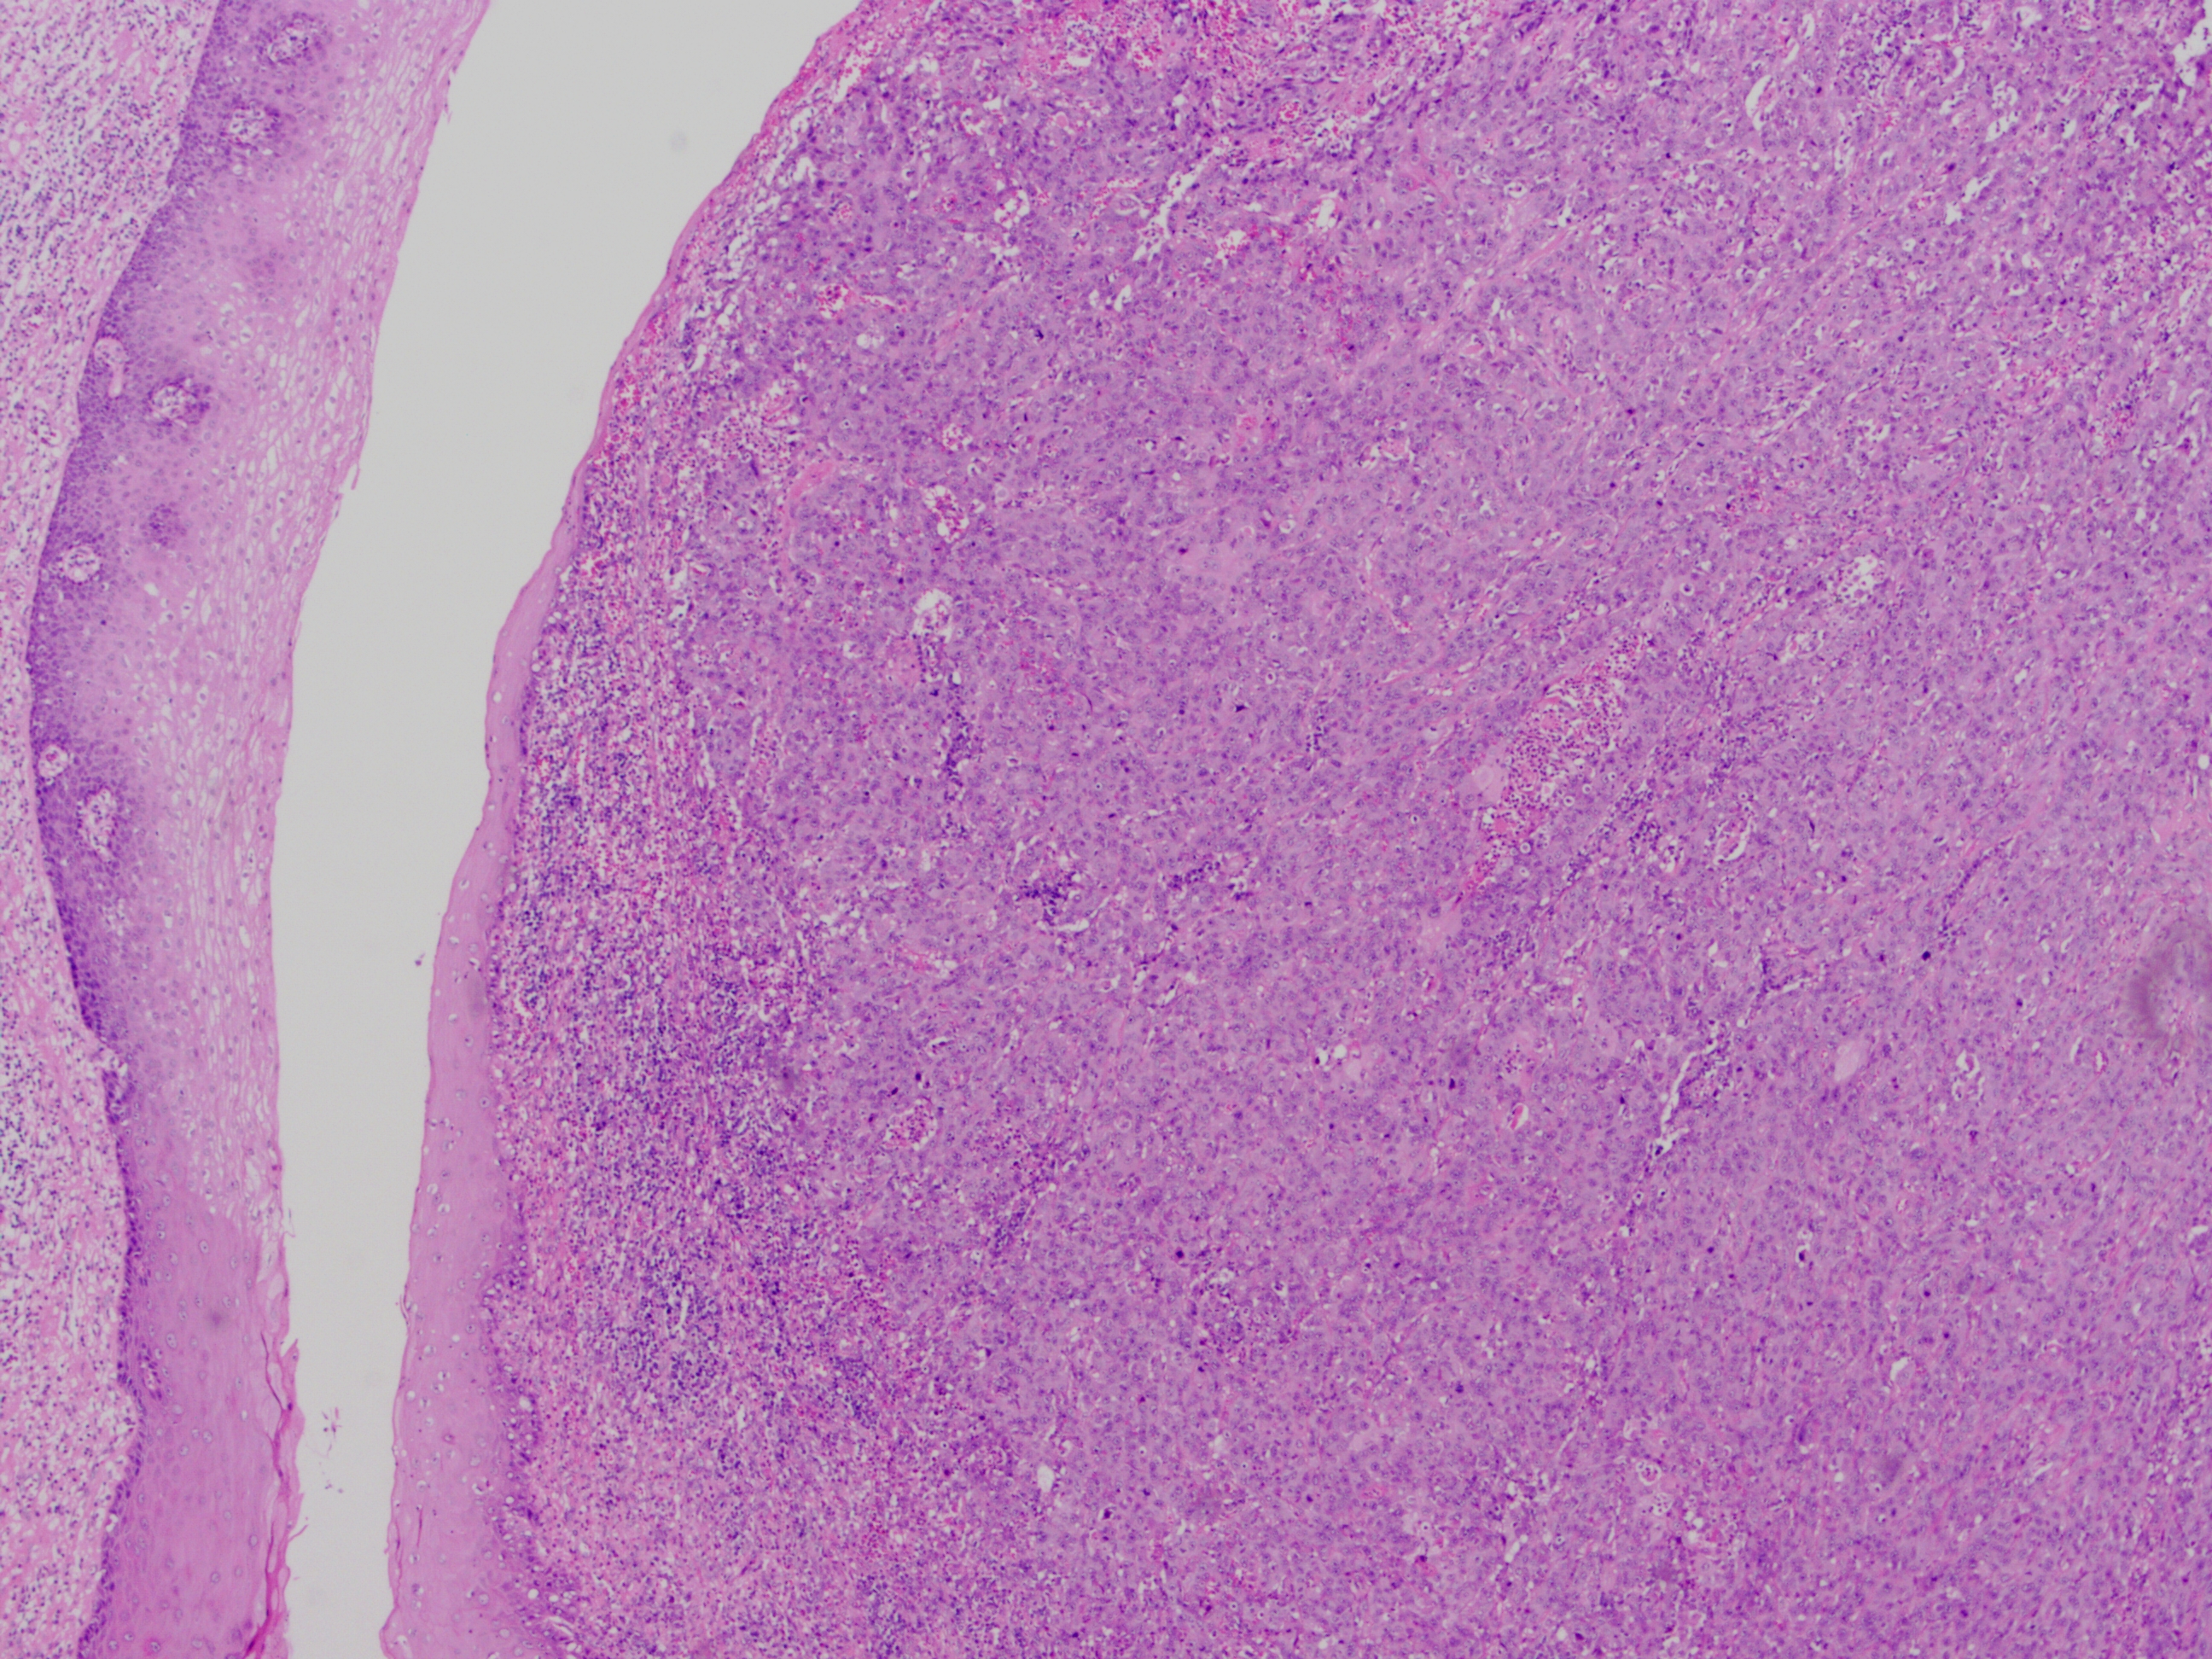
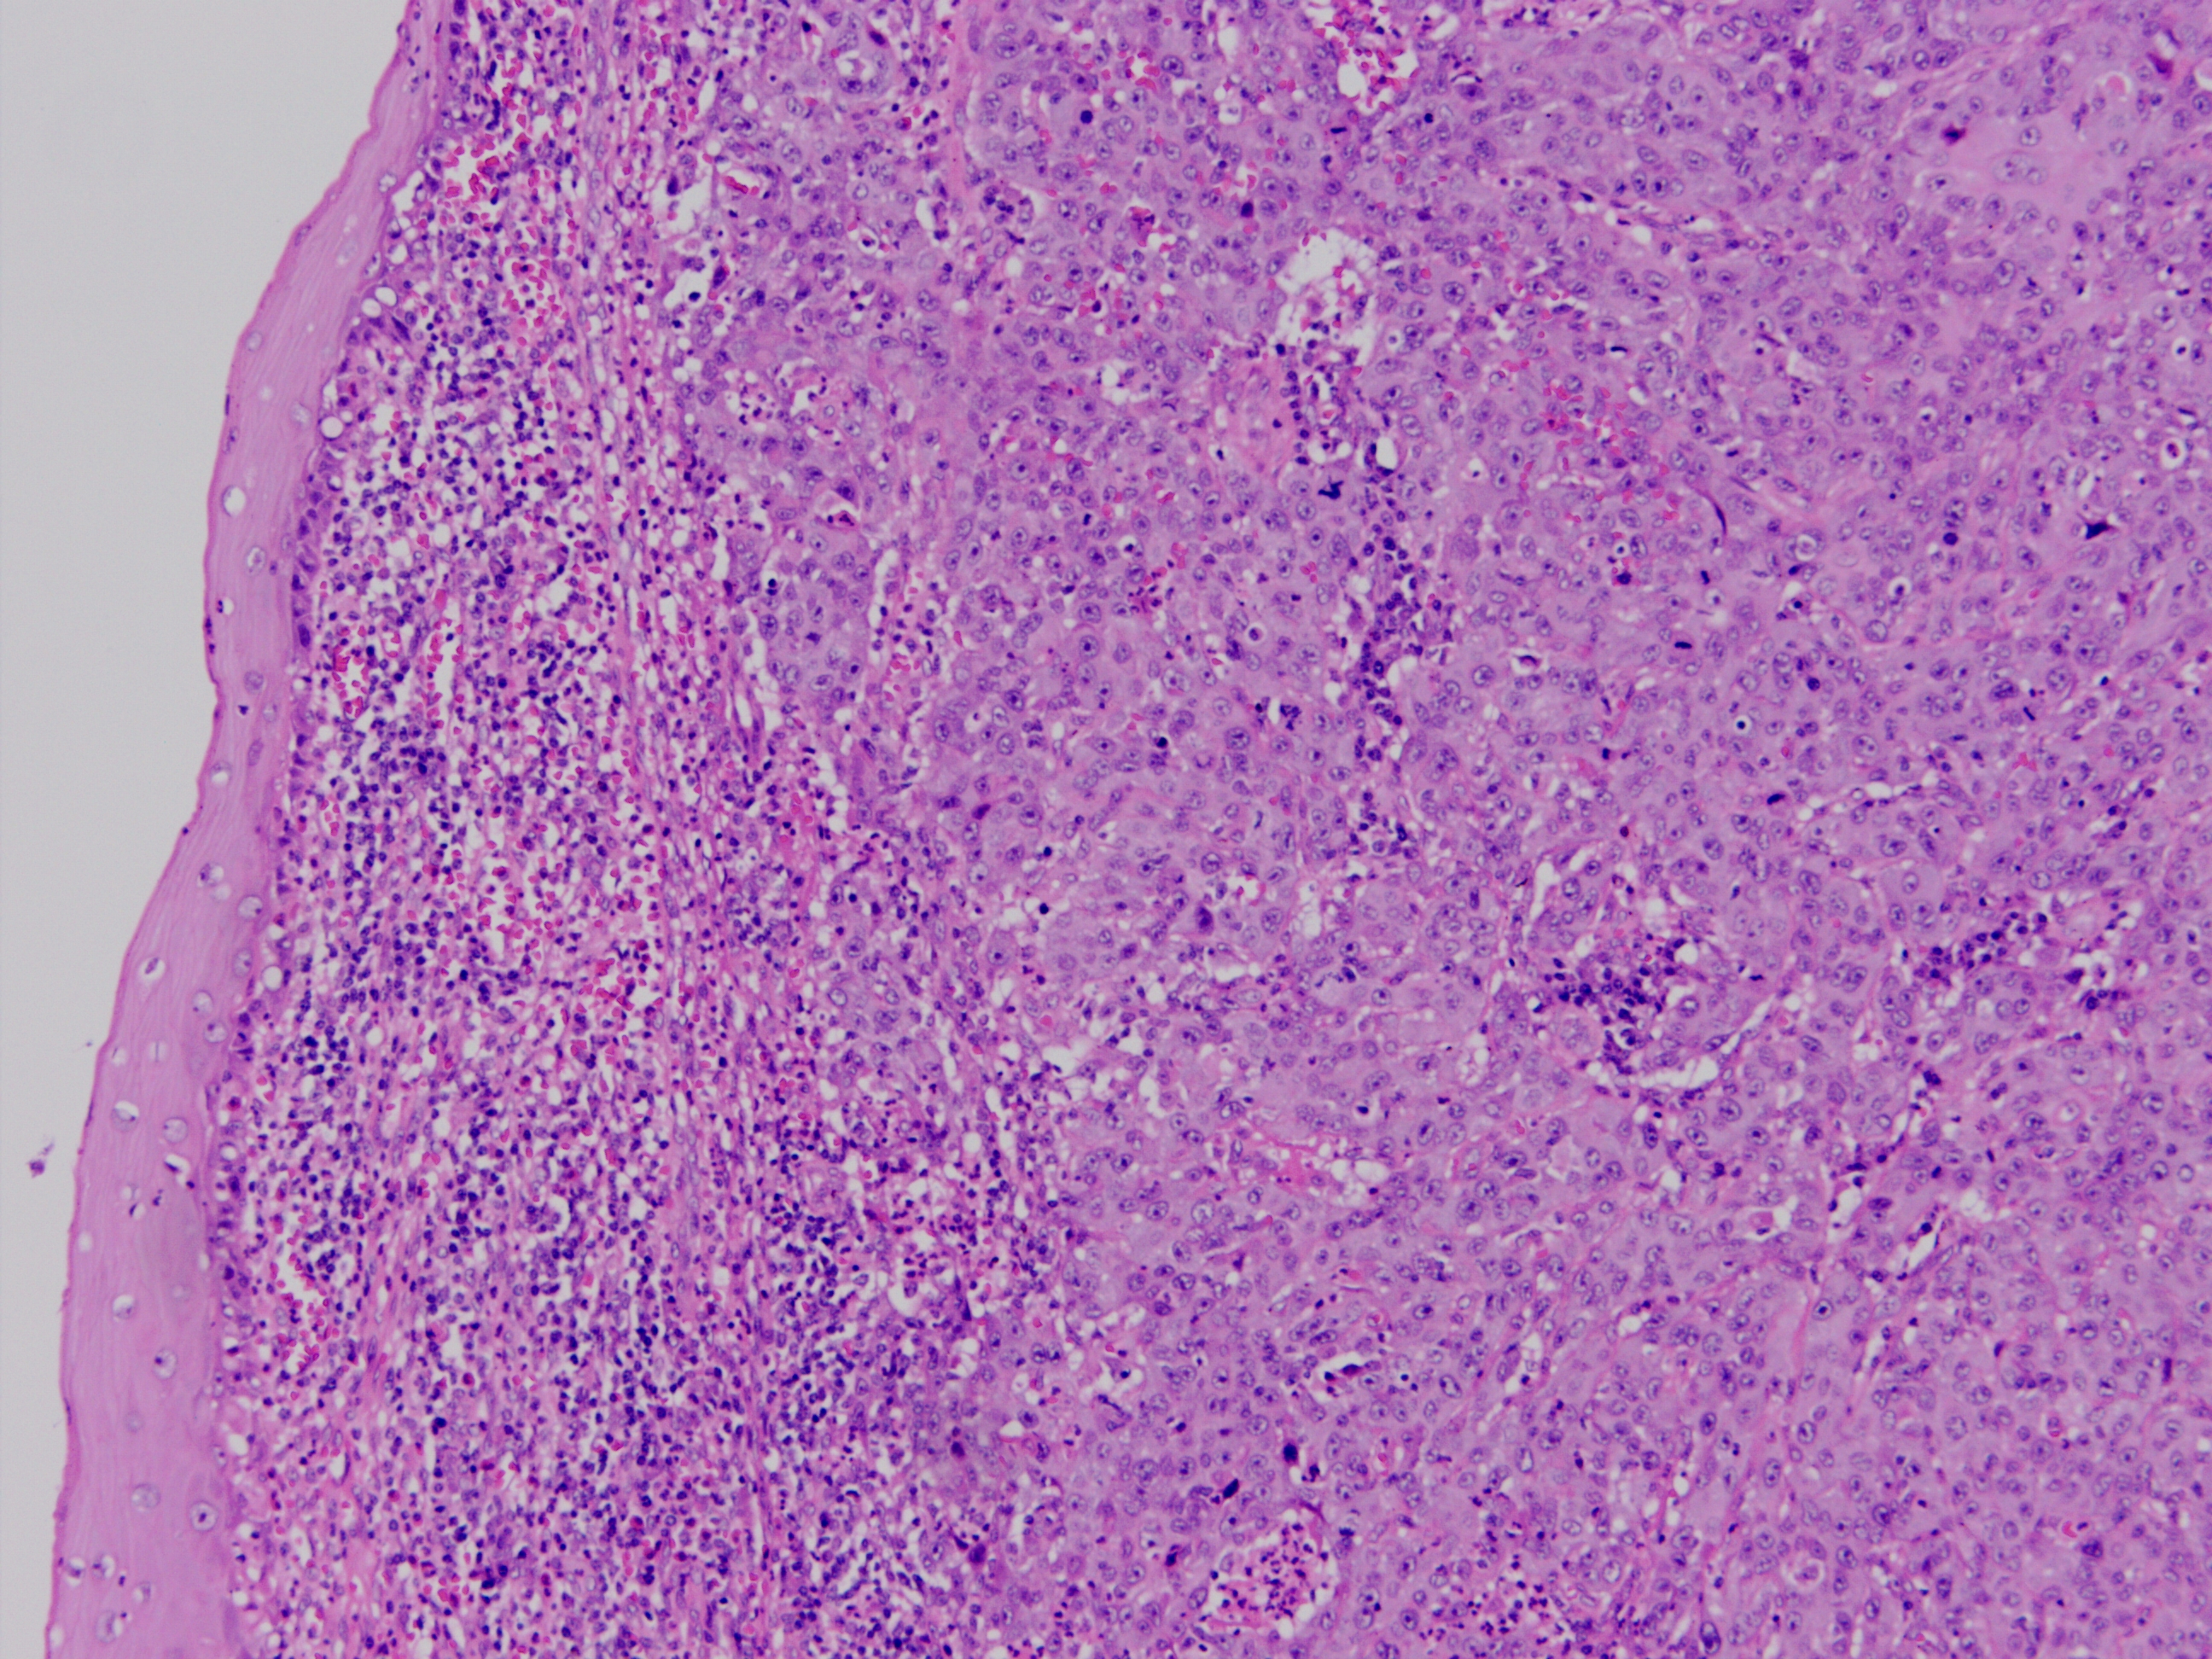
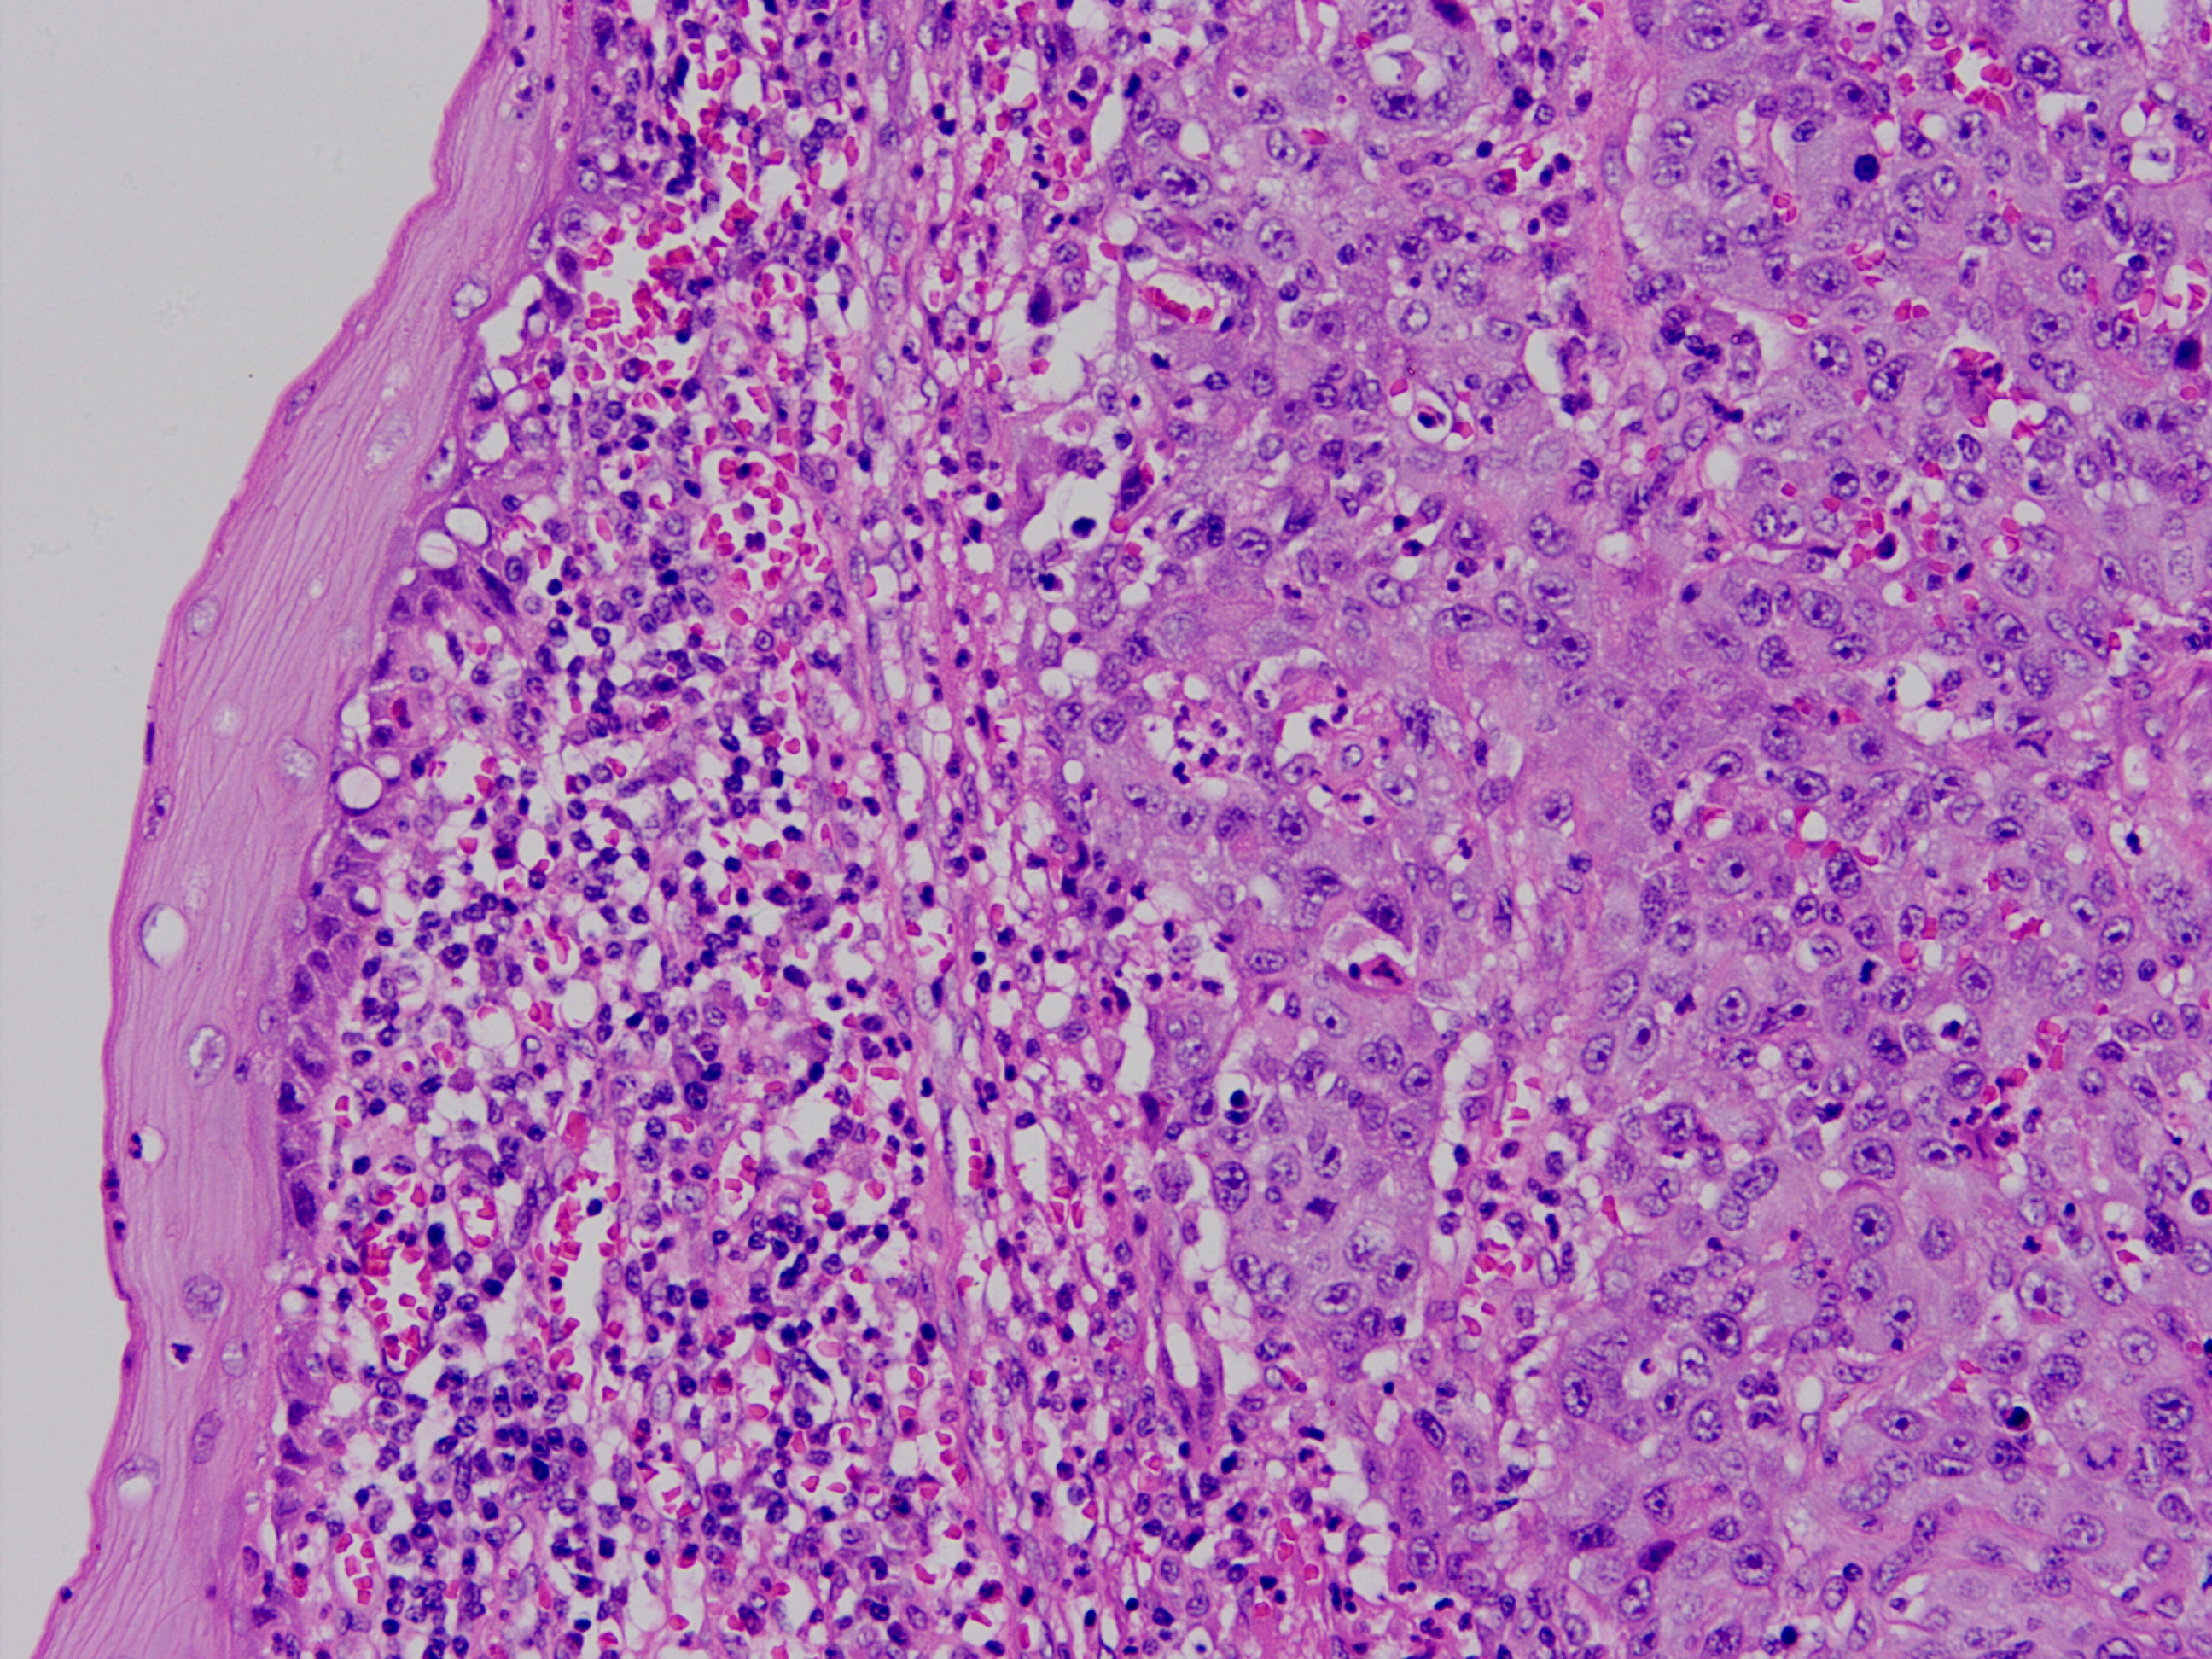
Three microscope photos at total magnifications of 40×, 100× and 200×, in that order: a lesion removed from the gingiva or jaw, stained with H&E, showing the lesion.
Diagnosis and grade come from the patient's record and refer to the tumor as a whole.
The diagnosis is oral squamous cell carcinoma, poorly differentiated.